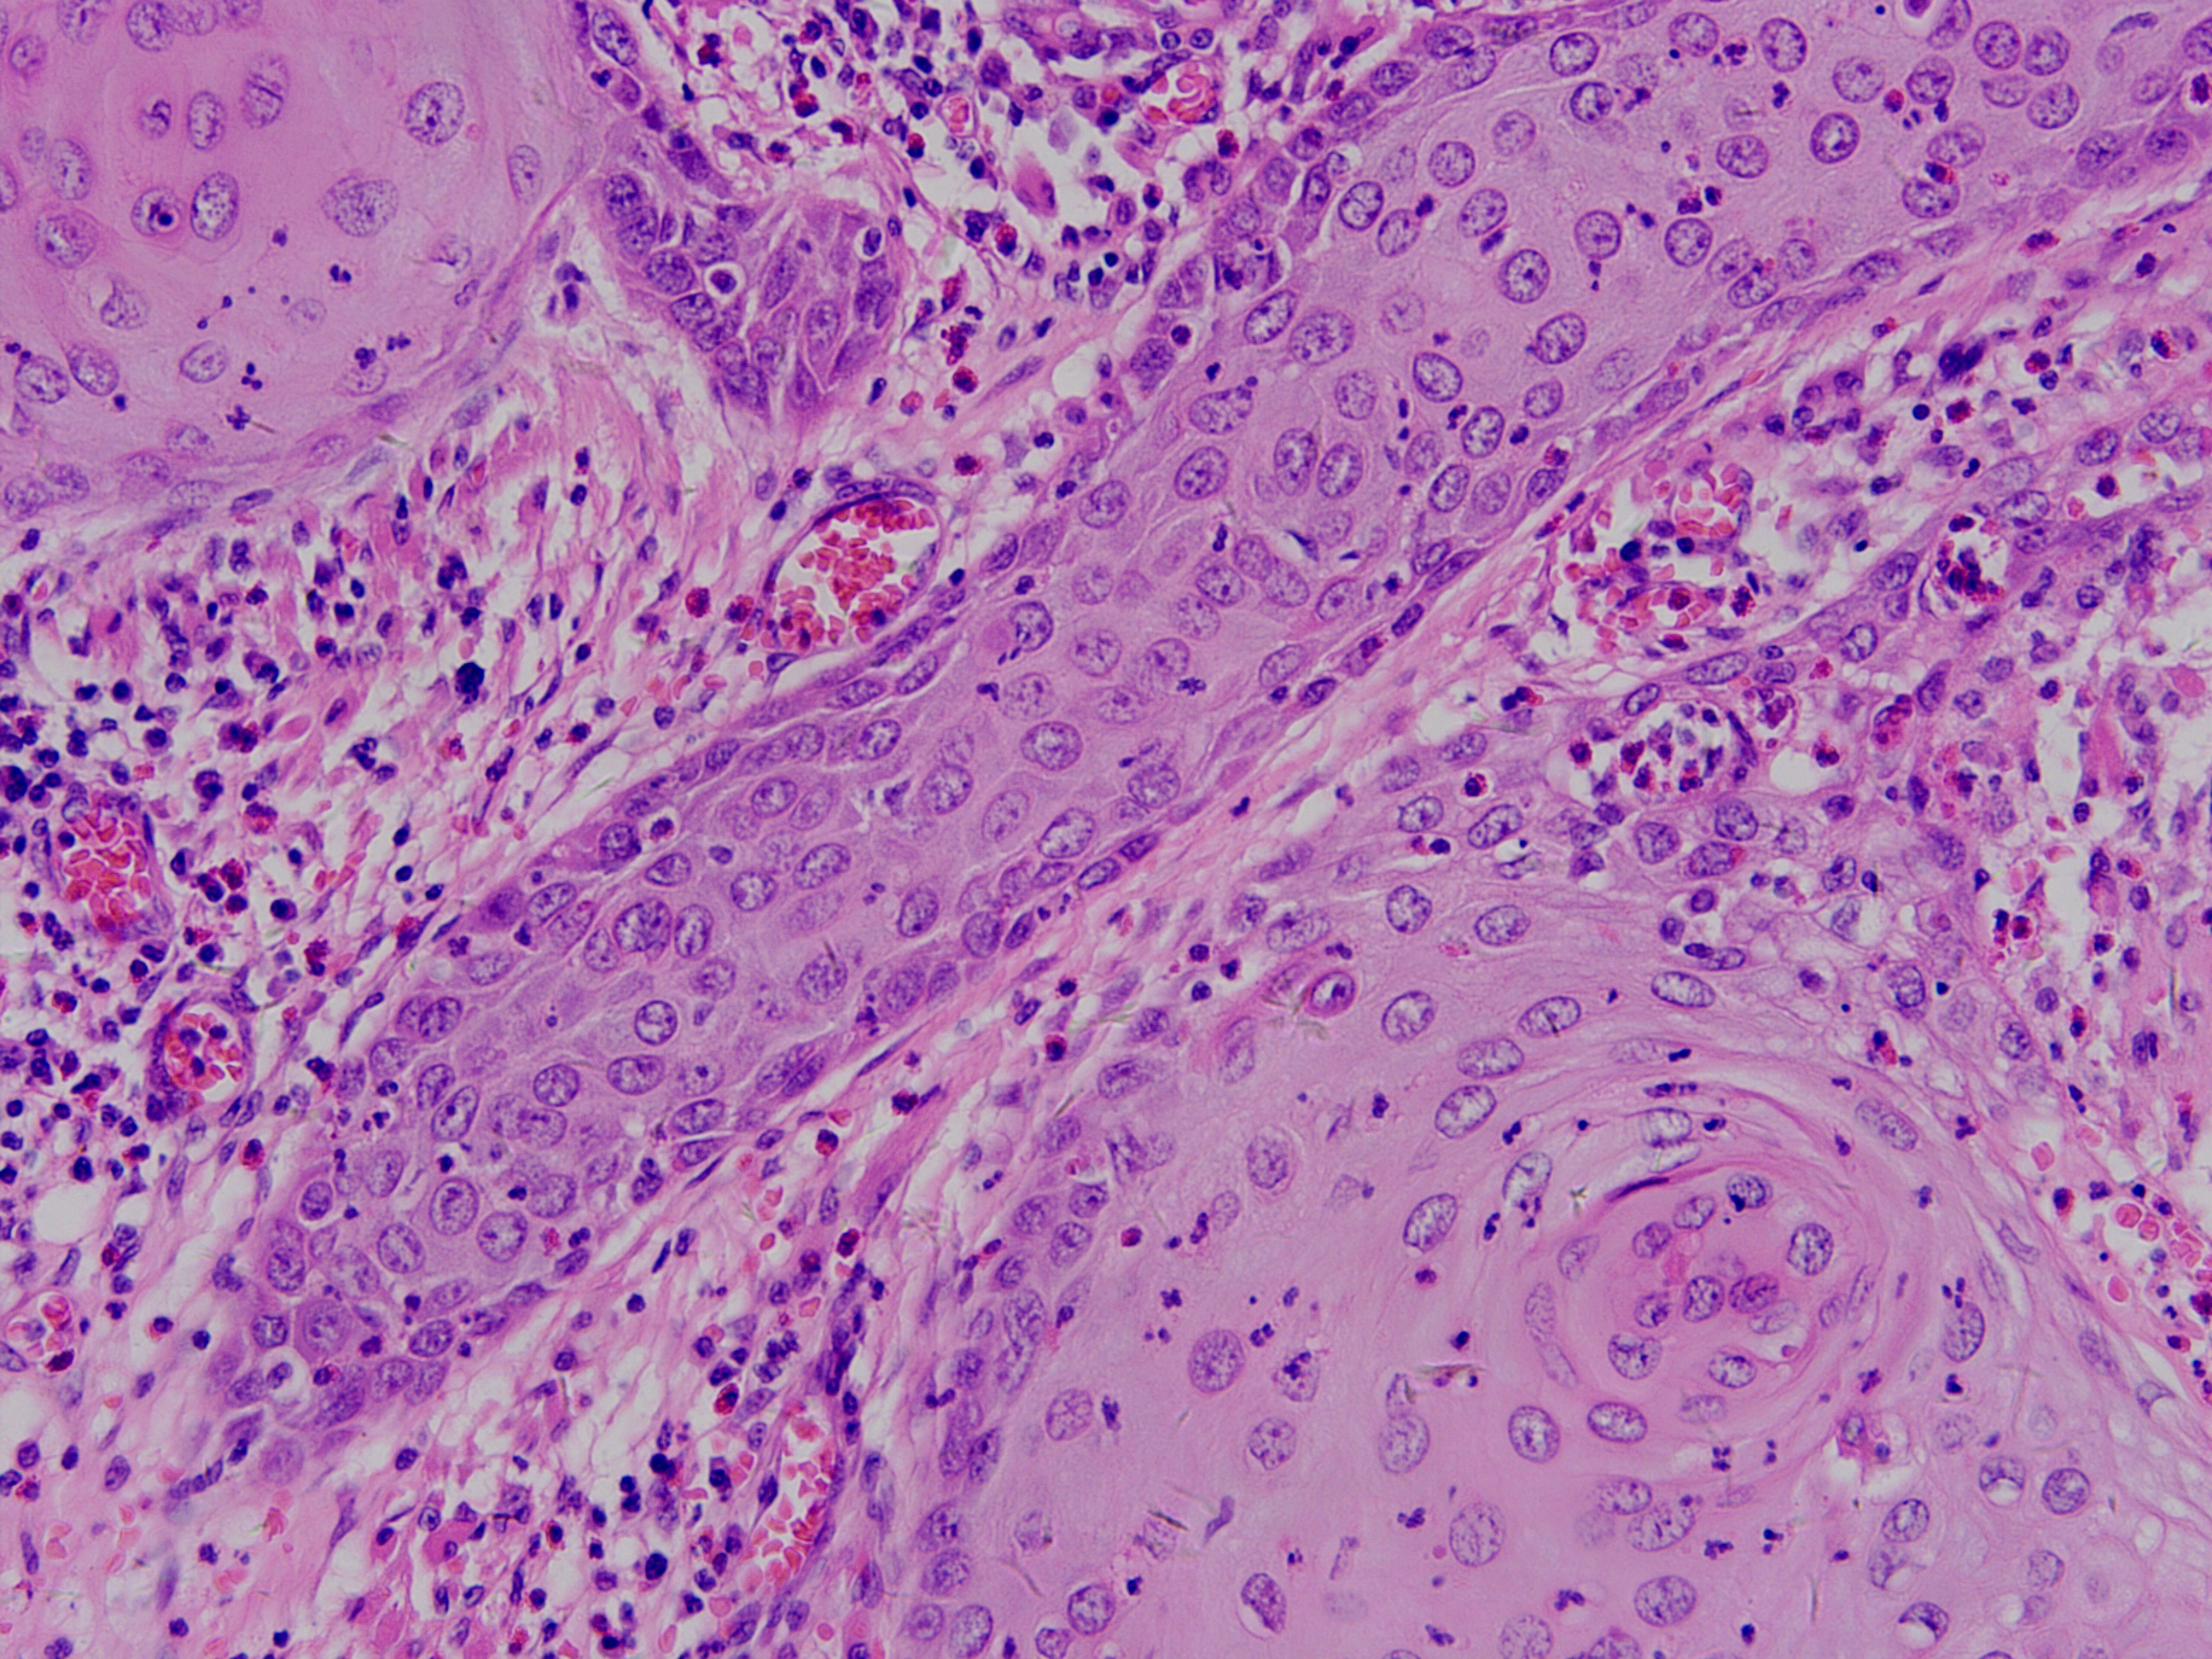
Above: 20× objective.
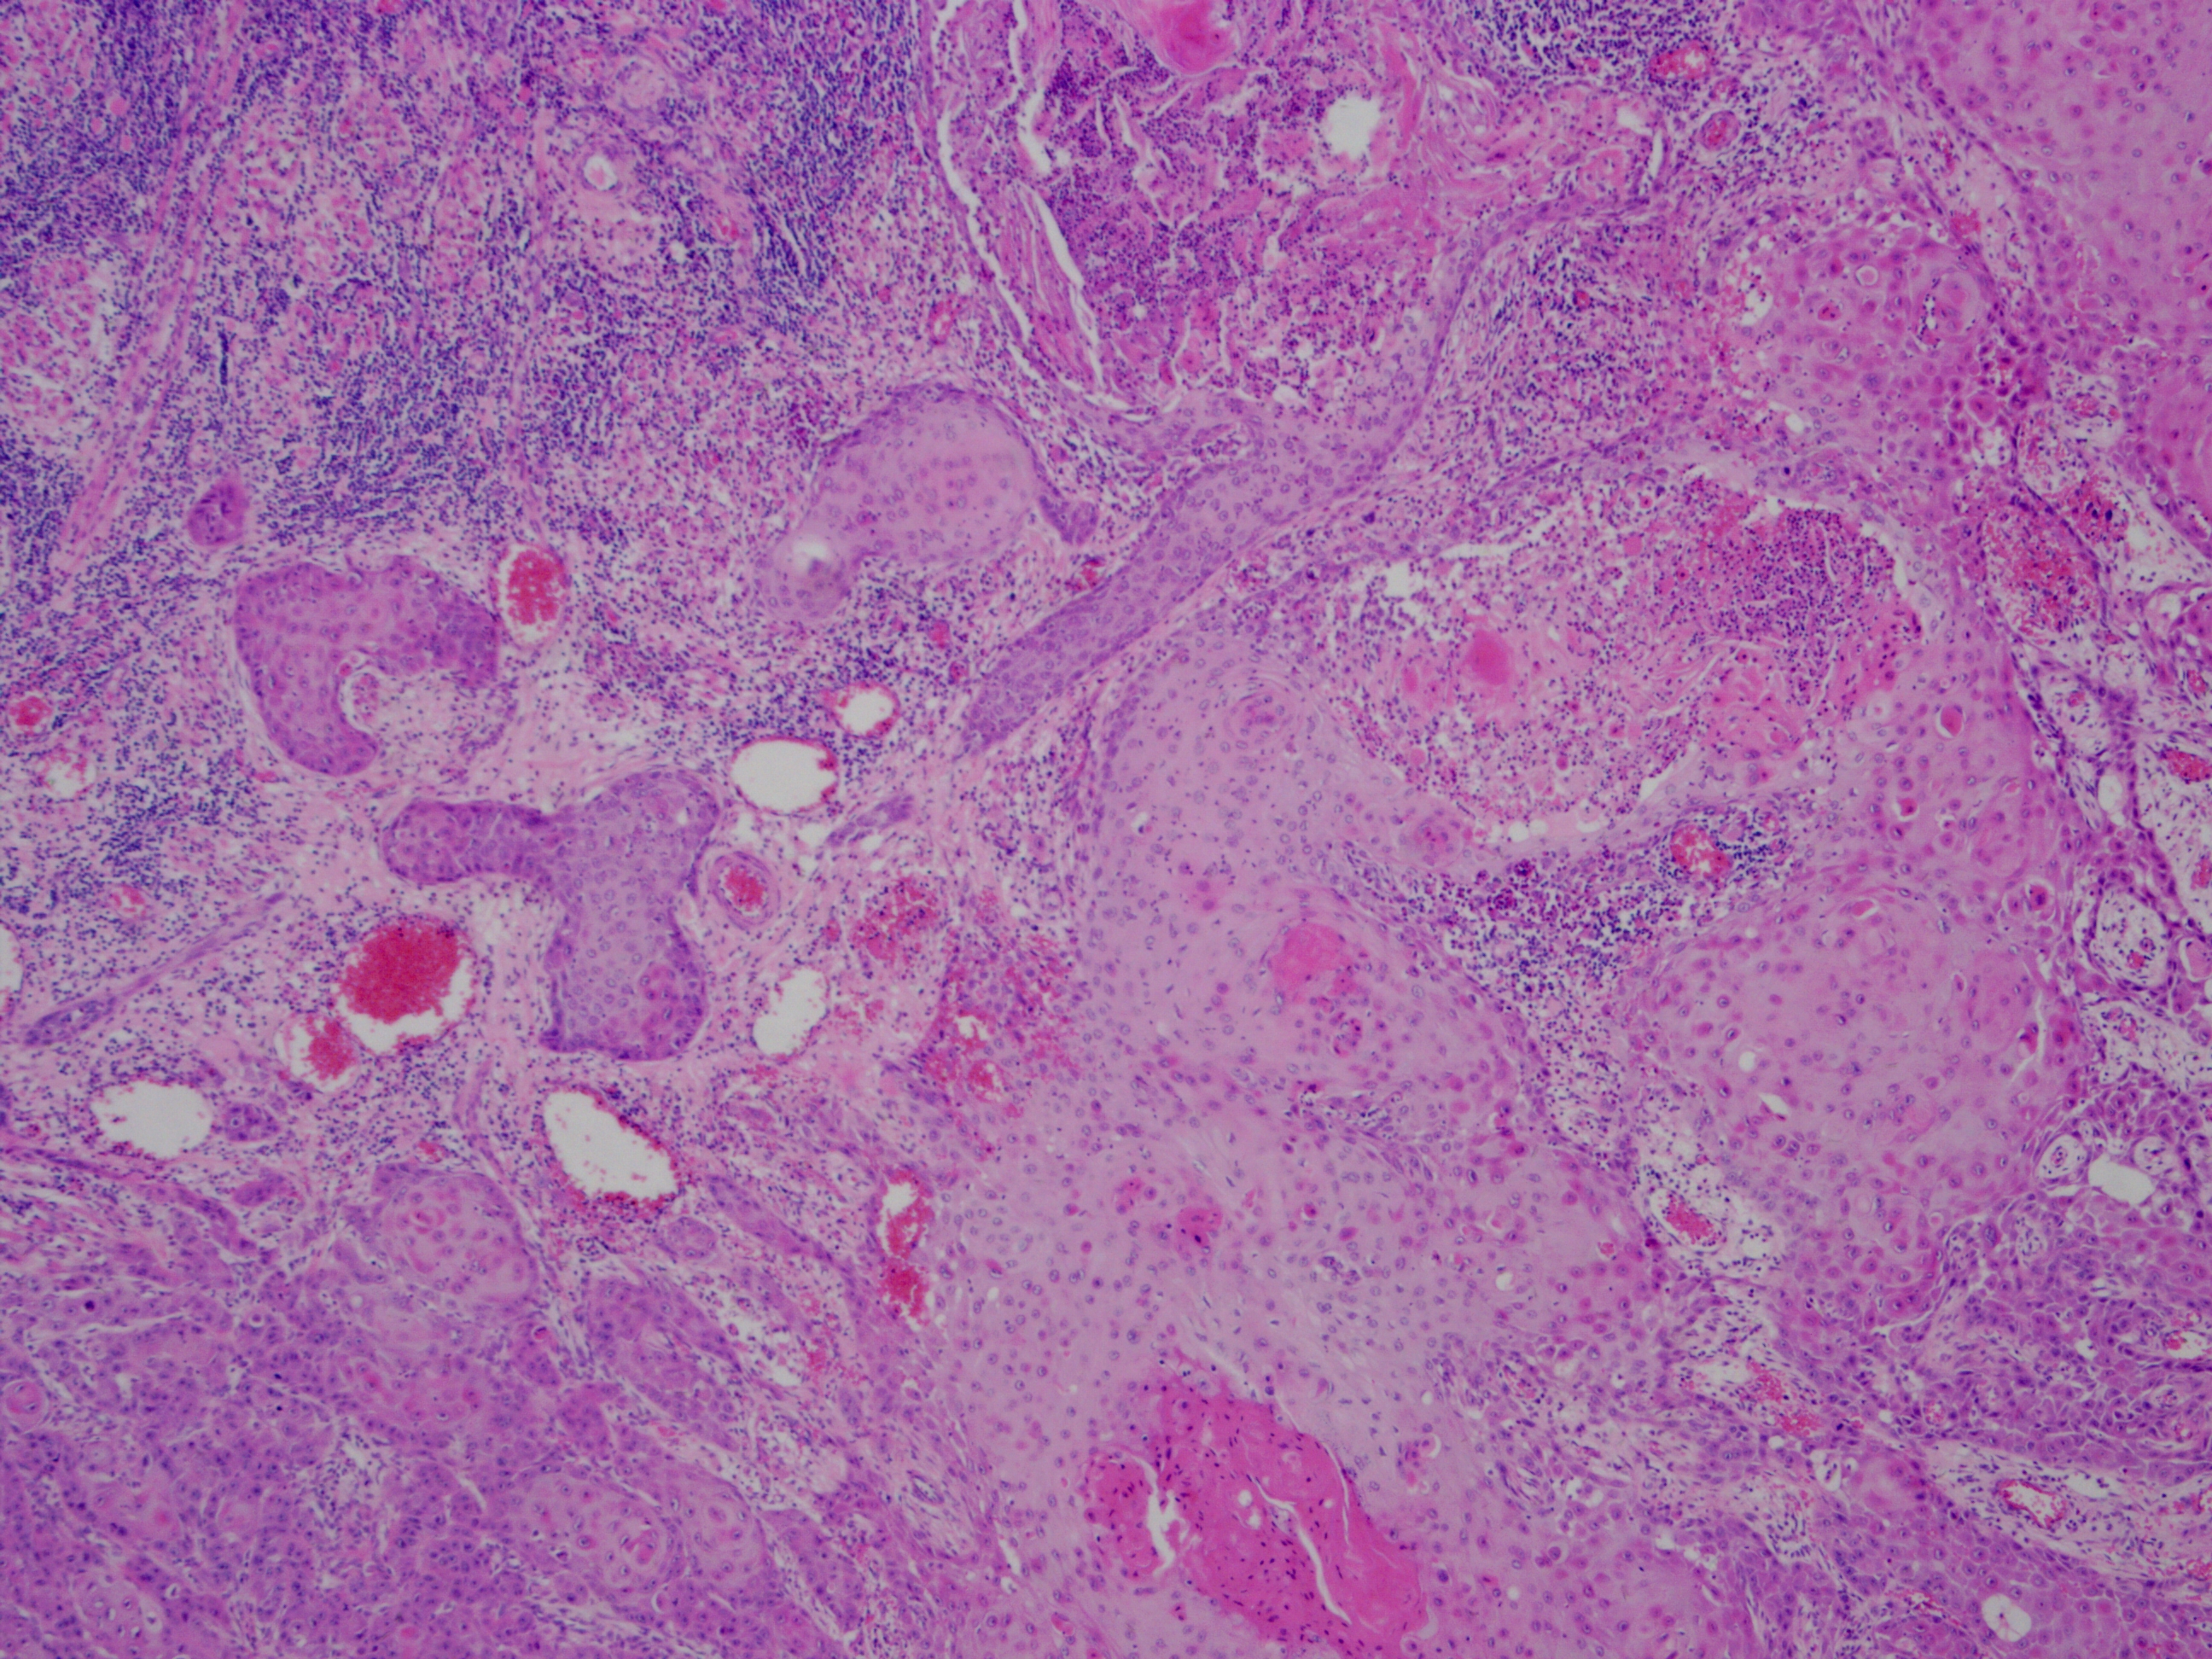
Above: 4× objective.
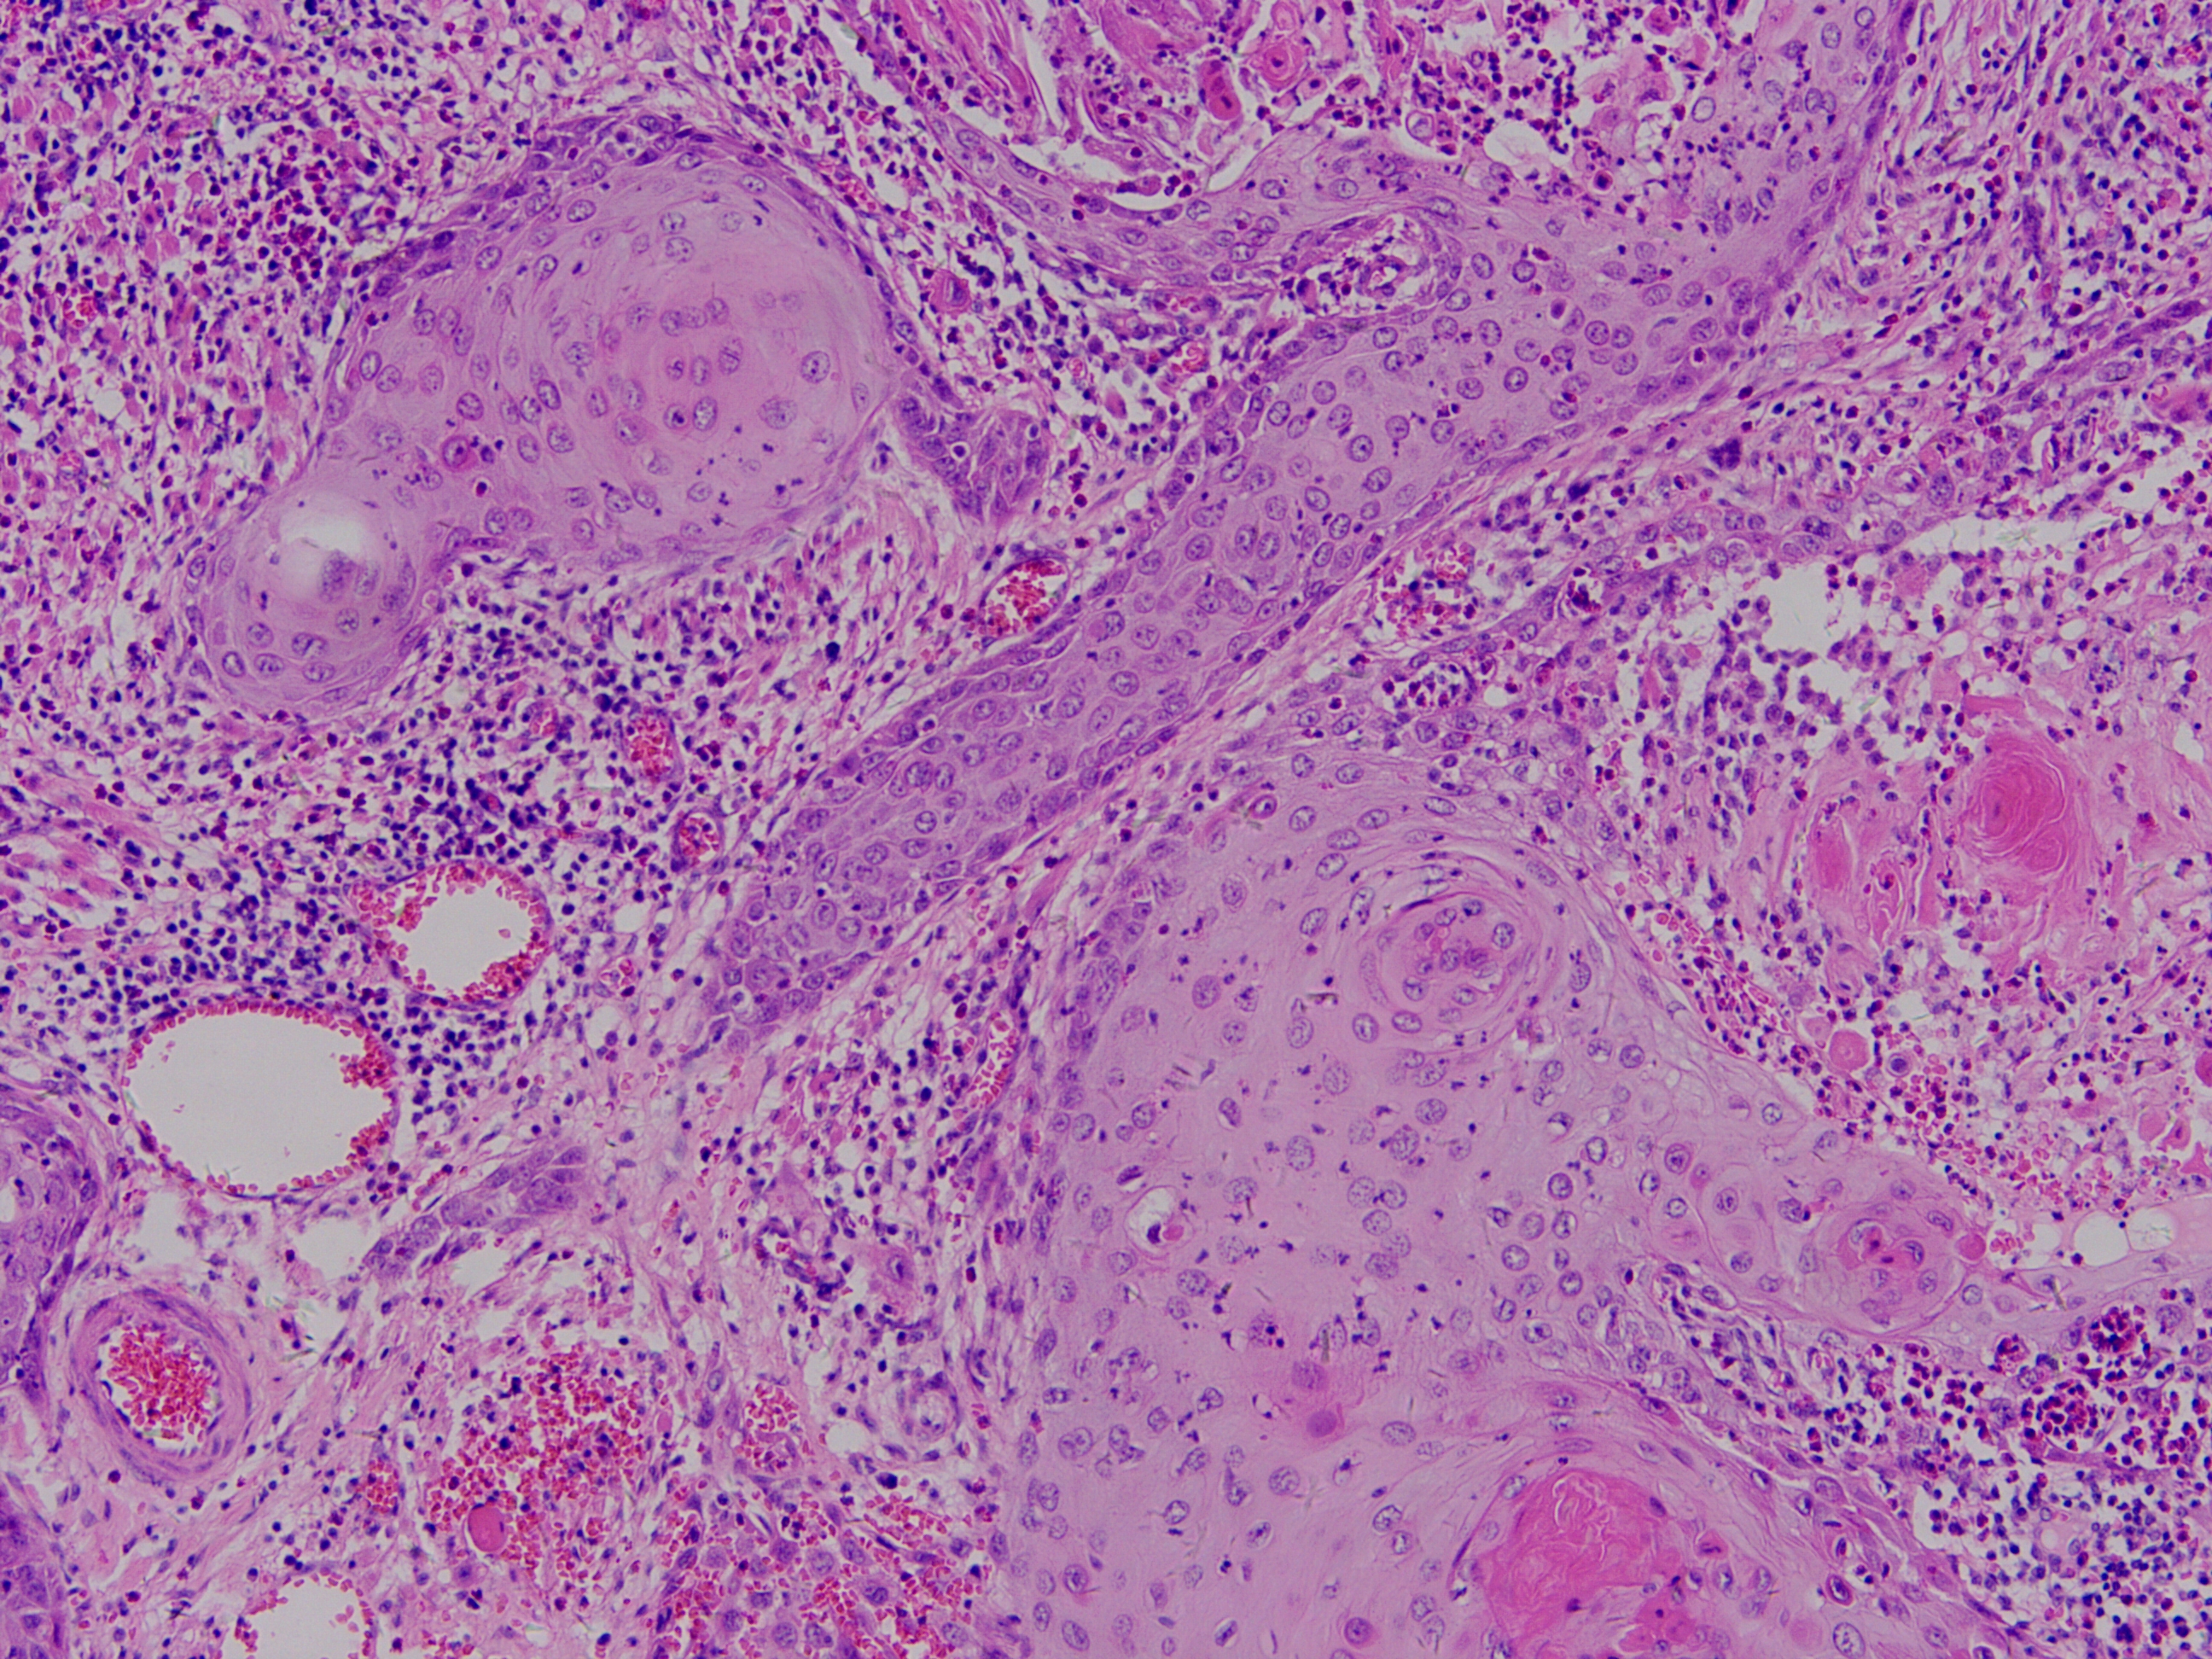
Above: 10× objective.
H&E section from the tongue showing the center of the lesion.
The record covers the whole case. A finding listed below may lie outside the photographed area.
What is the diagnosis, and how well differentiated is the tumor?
Squamous cell carcinoma (SCC), well differentiated.
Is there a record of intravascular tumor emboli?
No, none was recorded.
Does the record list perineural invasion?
No.
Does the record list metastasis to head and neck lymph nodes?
No.
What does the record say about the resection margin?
Clear of tumor.